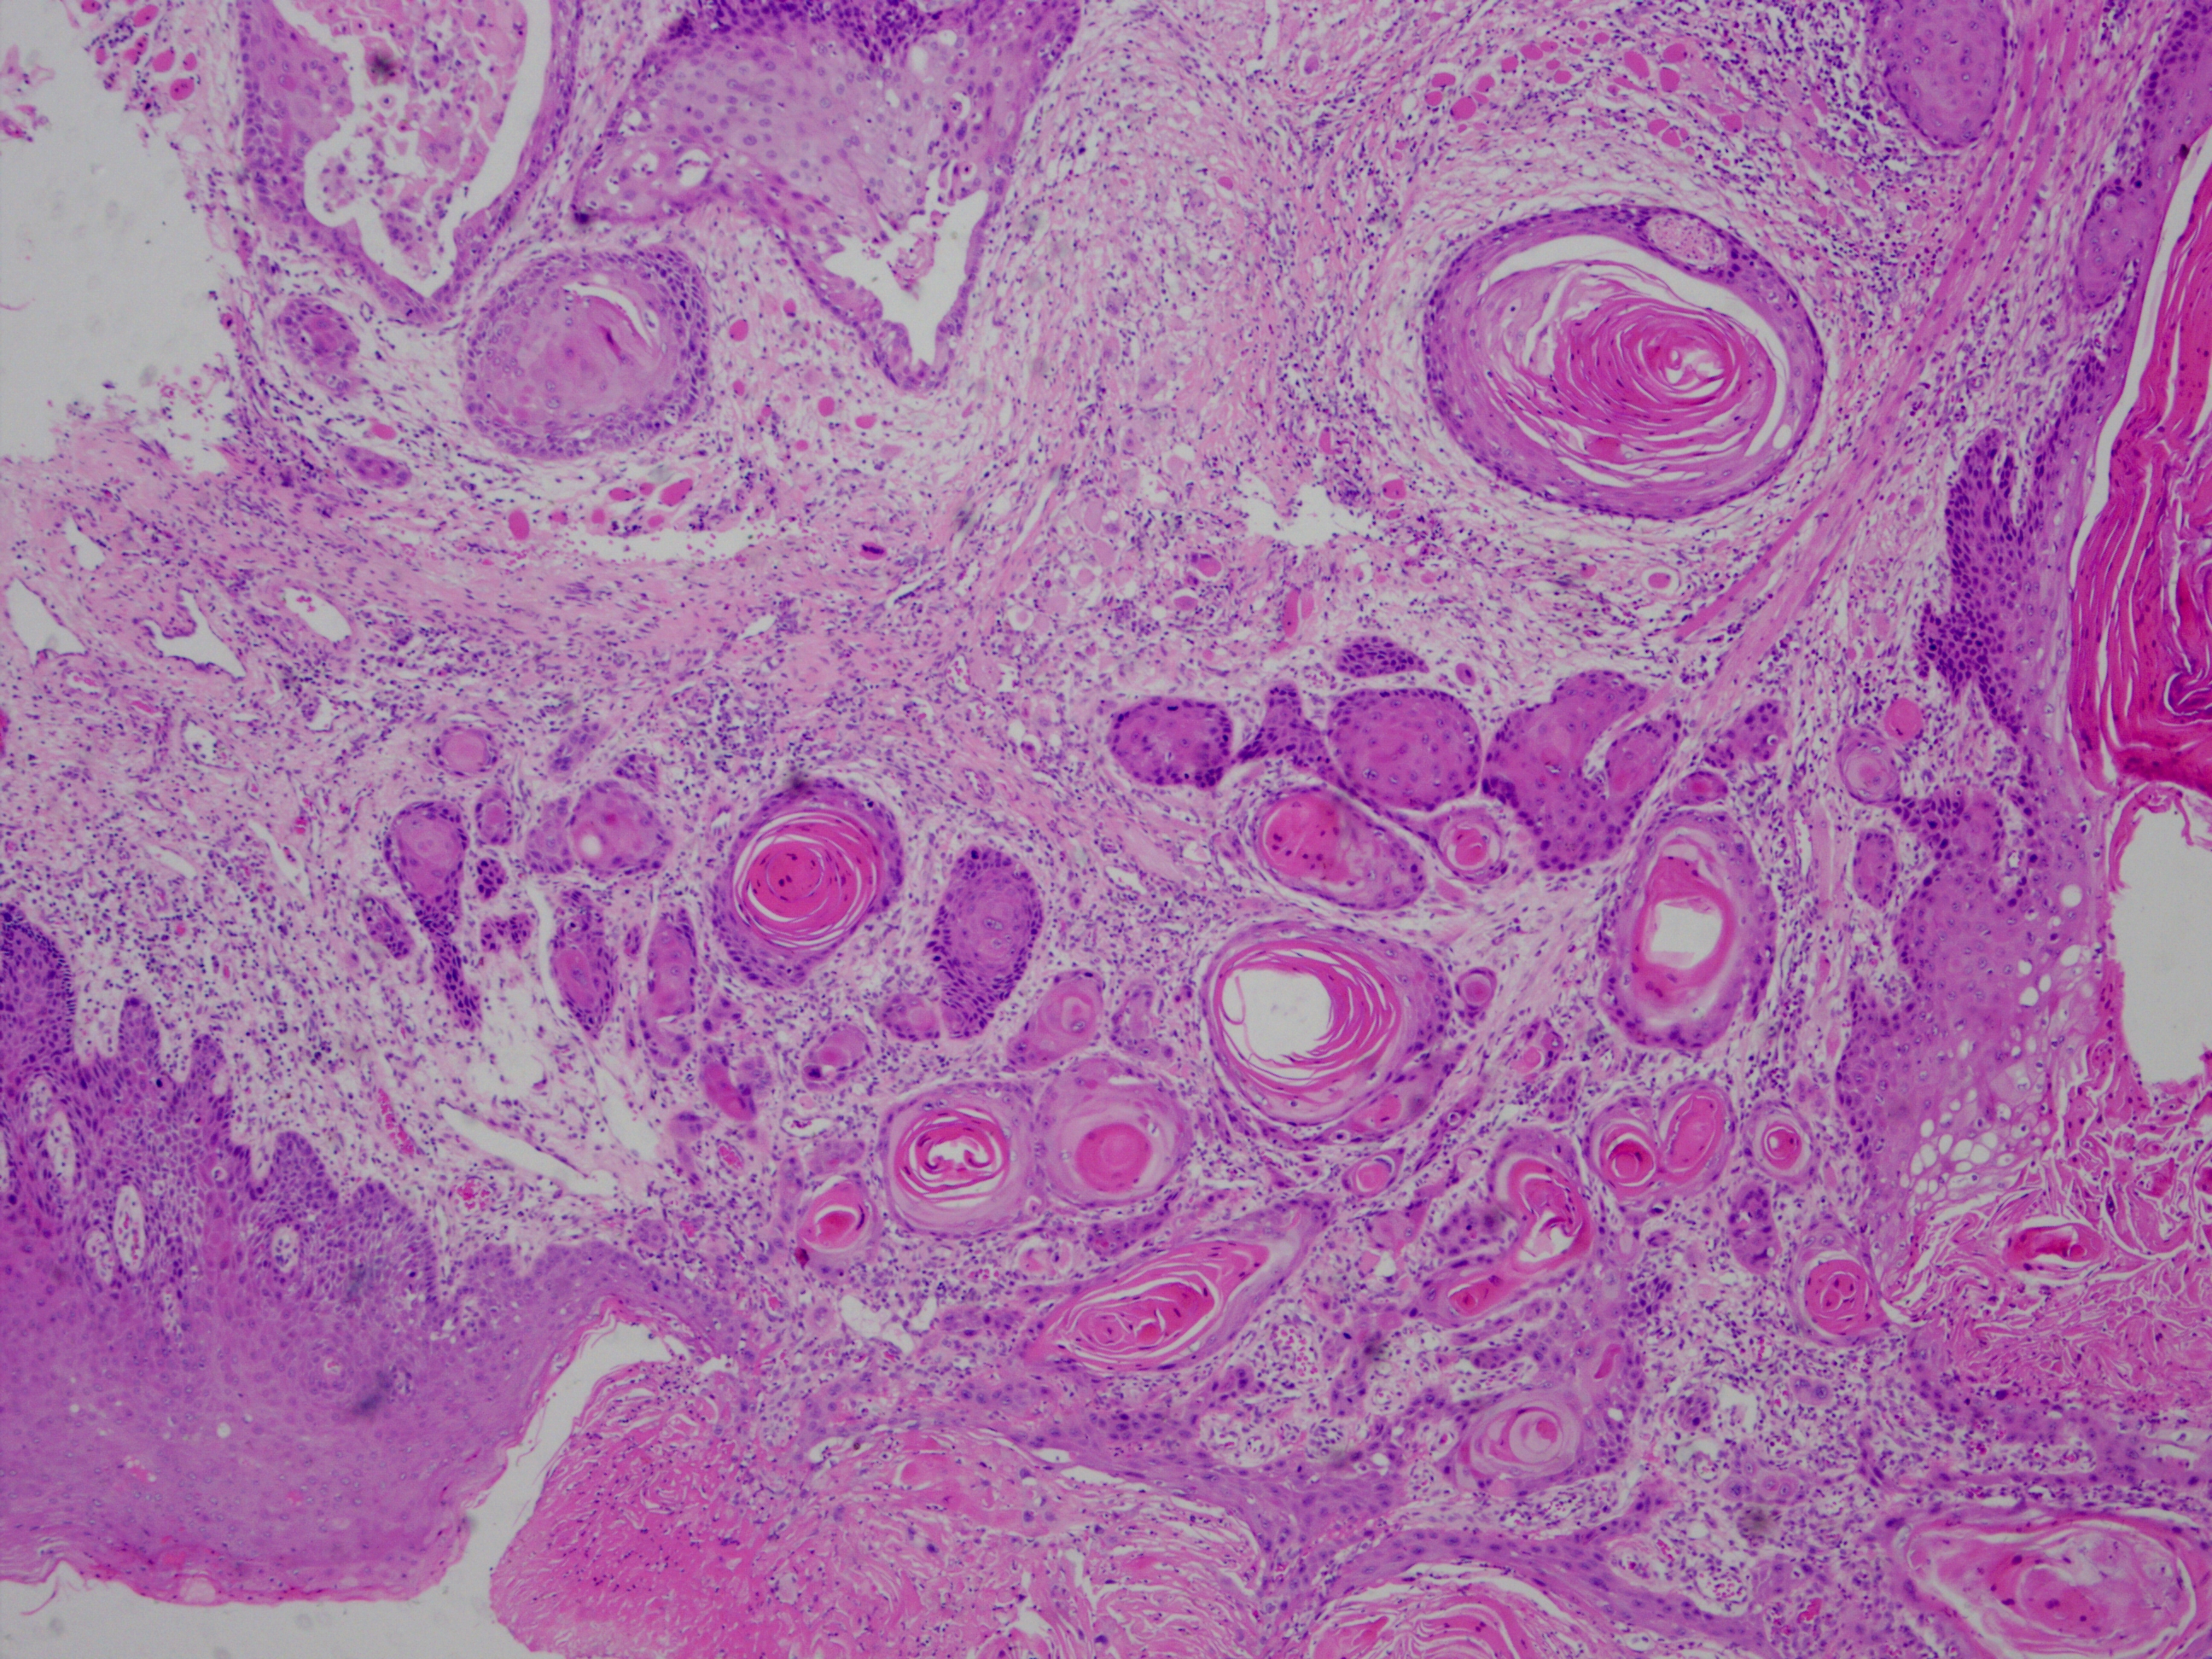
View 1: 4x objective.
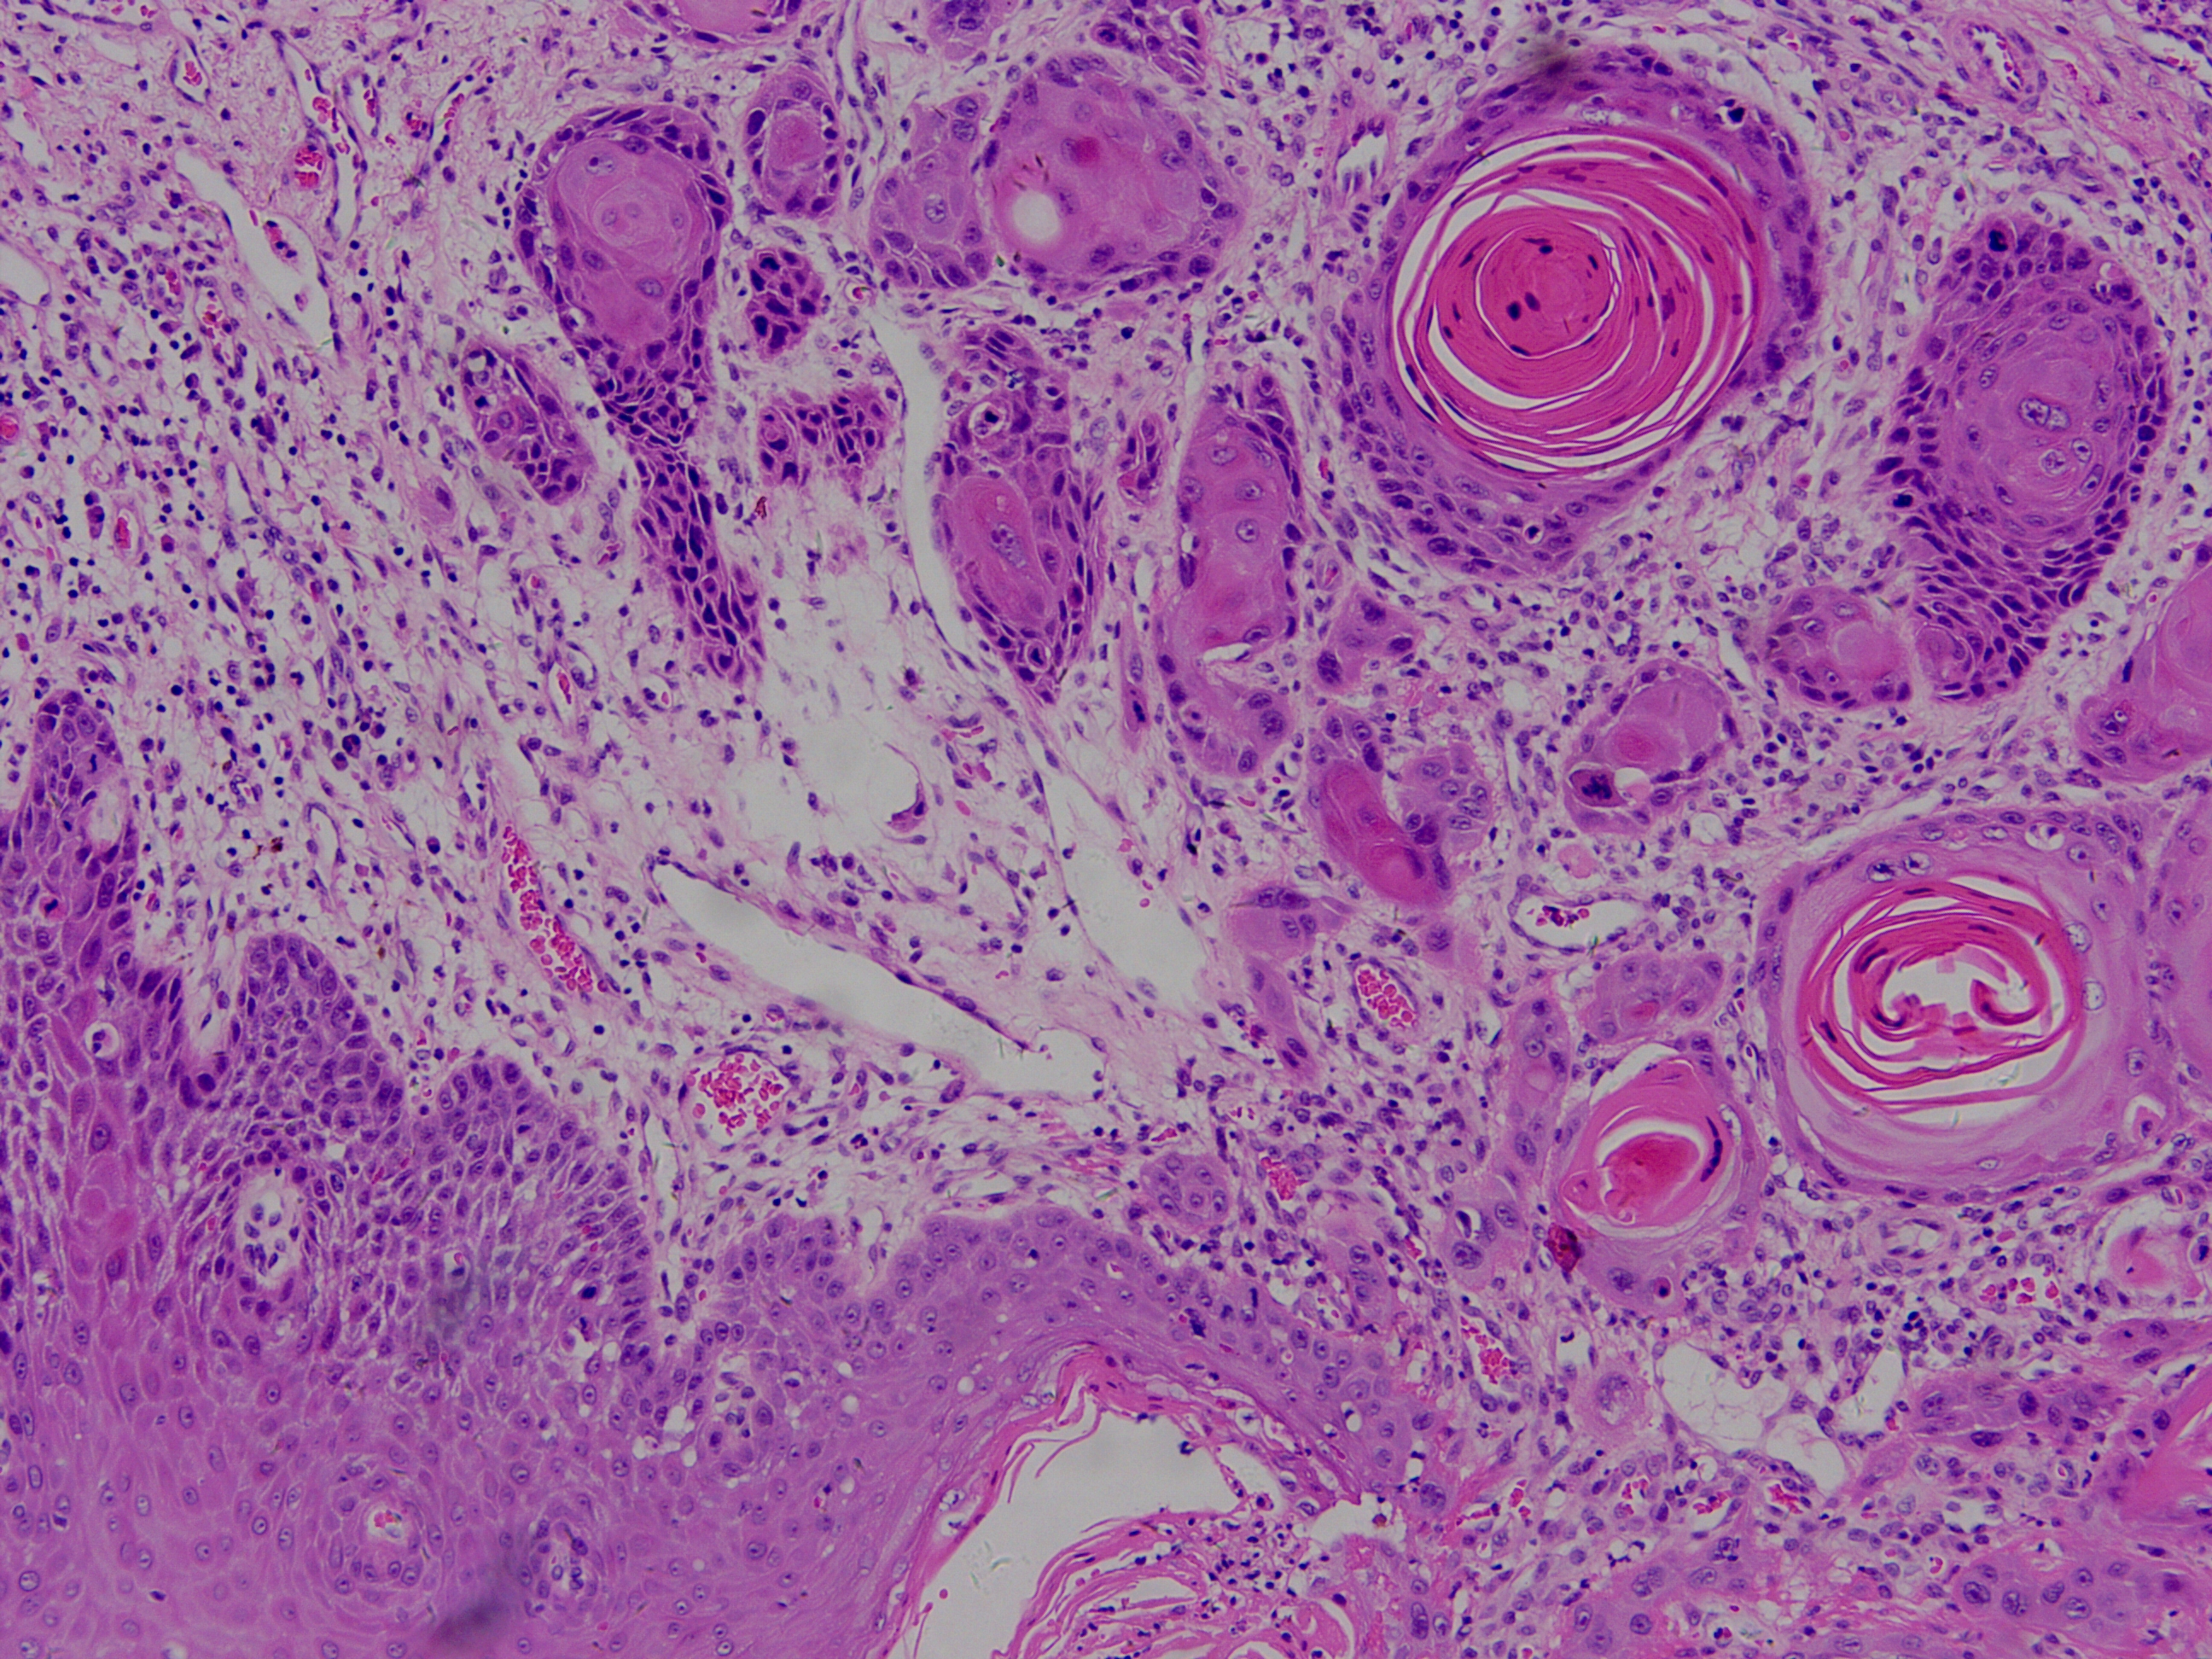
View 2: 10x objective.
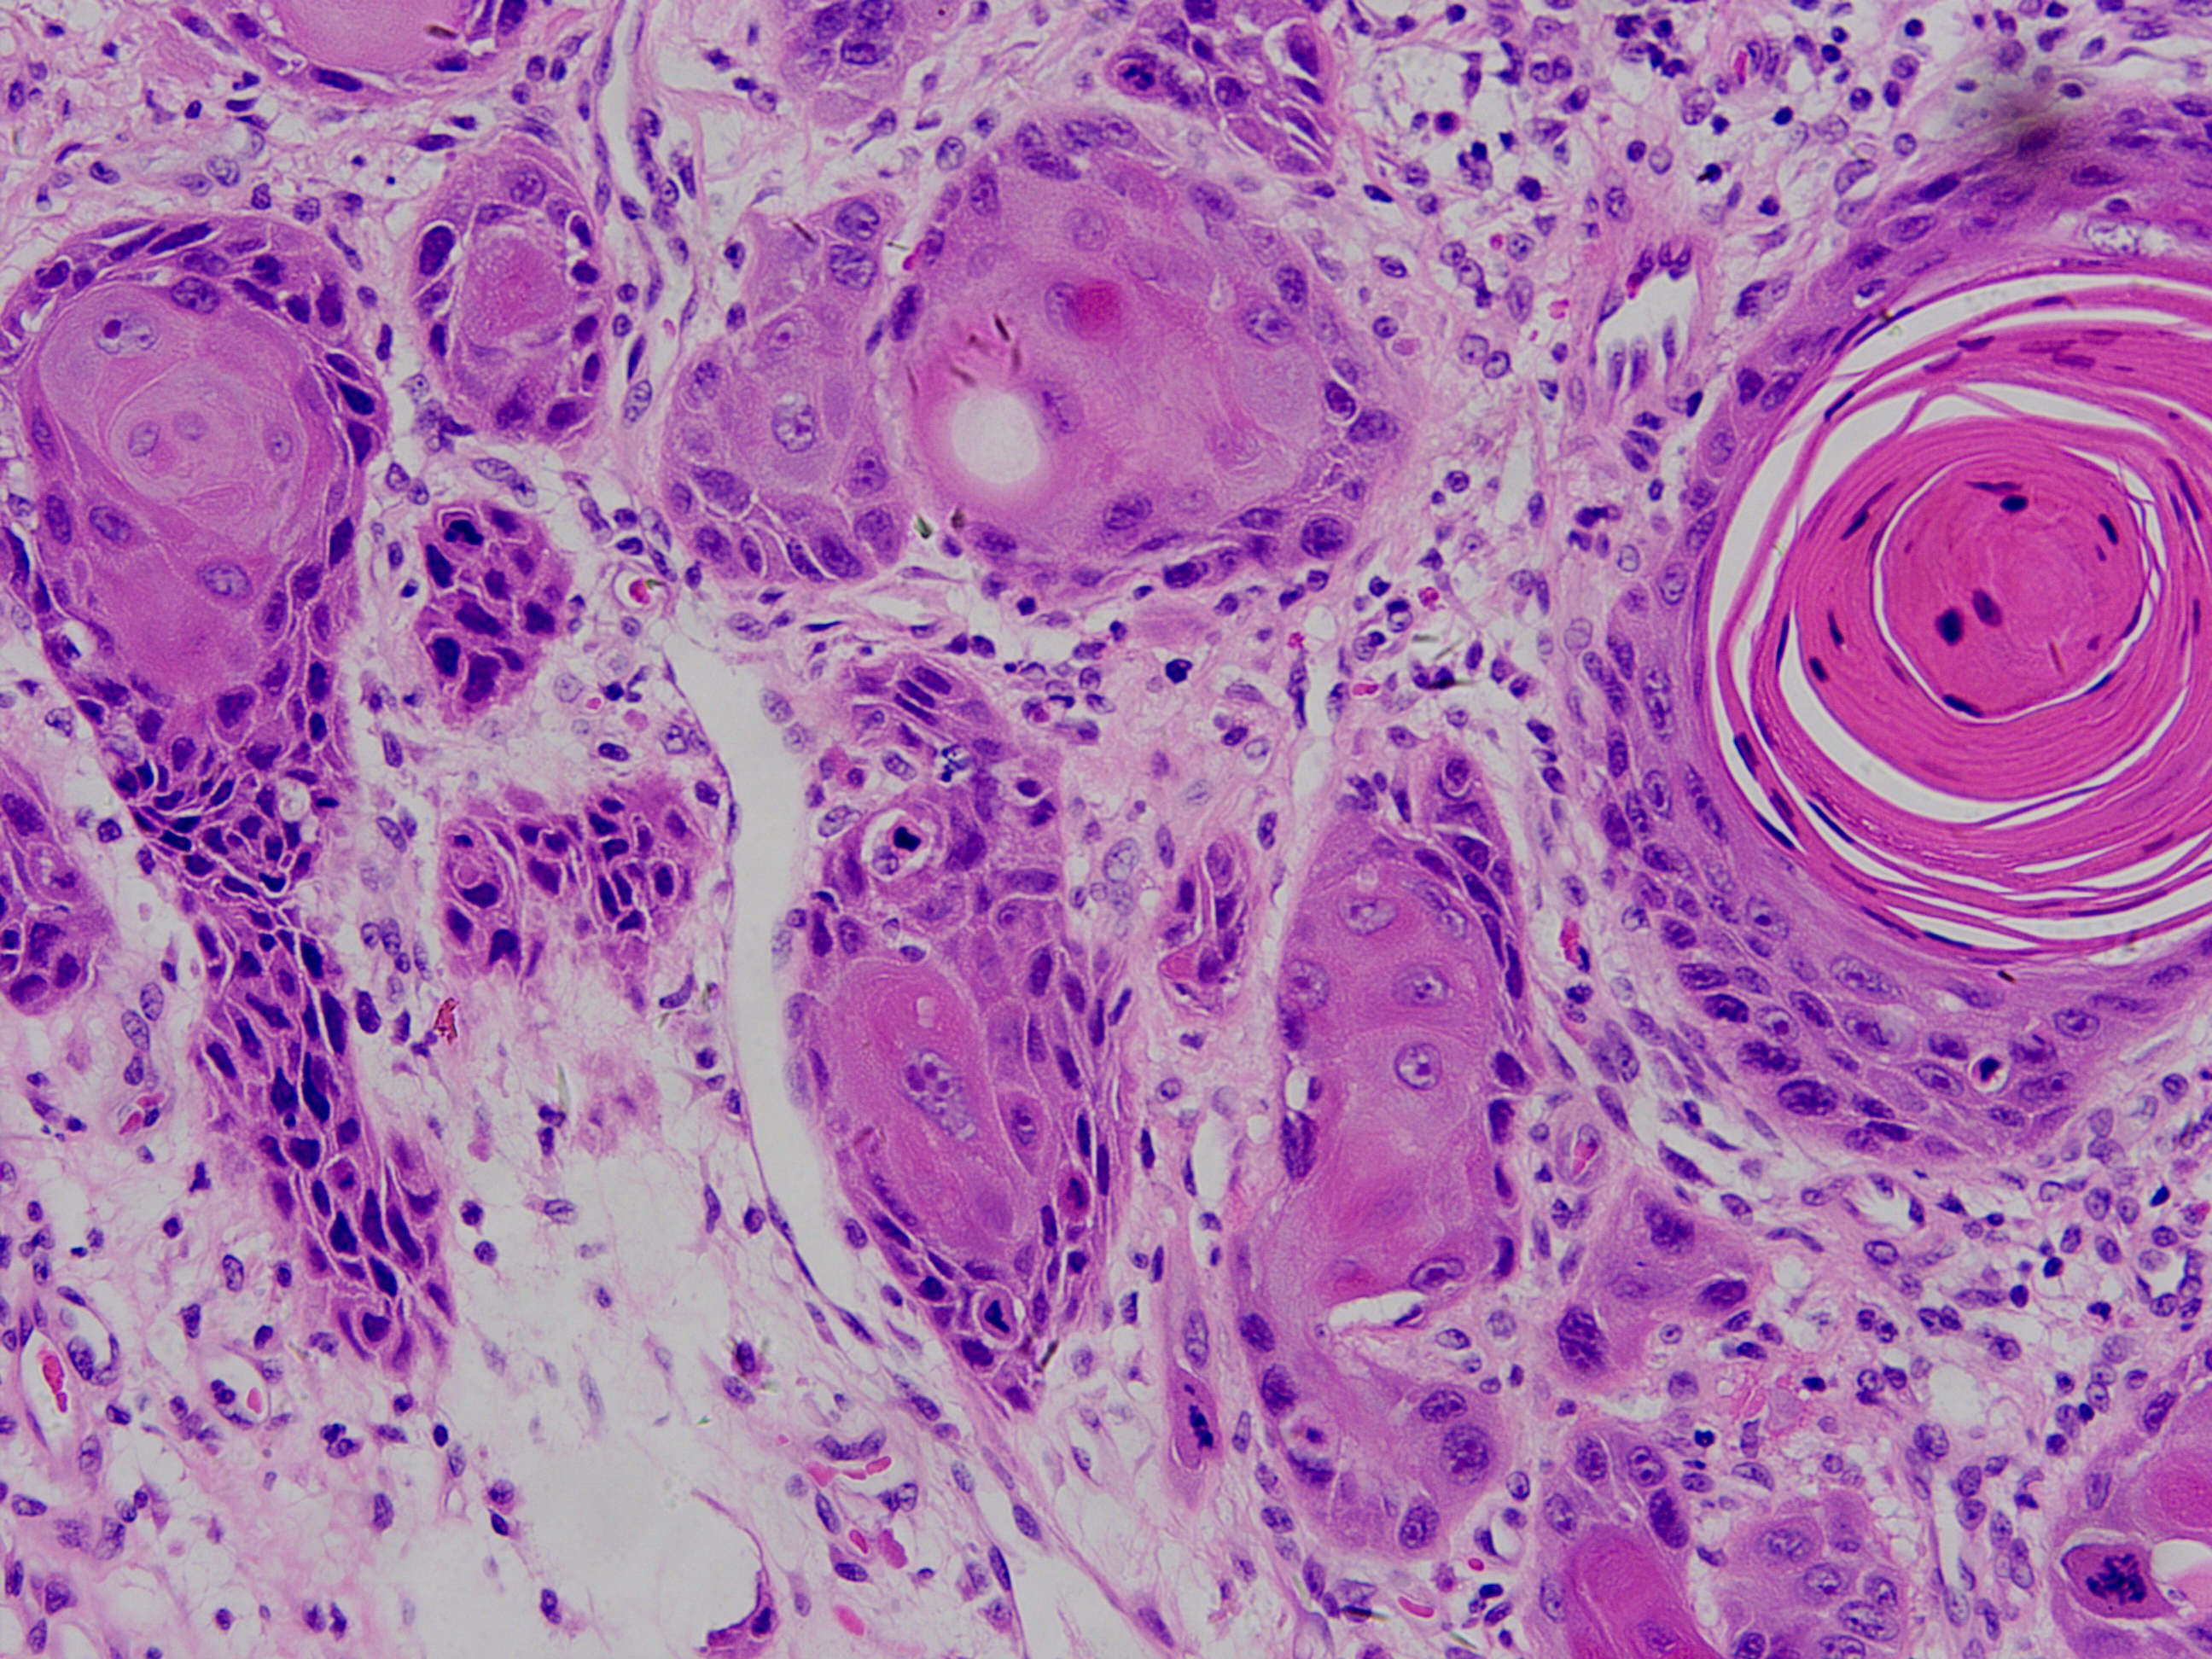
View 3: 20x objective.
Paraffin section from the tongue, H&E: three views of one area from the tumor.
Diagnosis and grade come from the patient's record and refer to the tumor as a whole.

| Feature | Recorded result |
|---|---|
| Diagnosis | squamous cell carcinoma |
| Tumor differentiation | moderately differentiated |